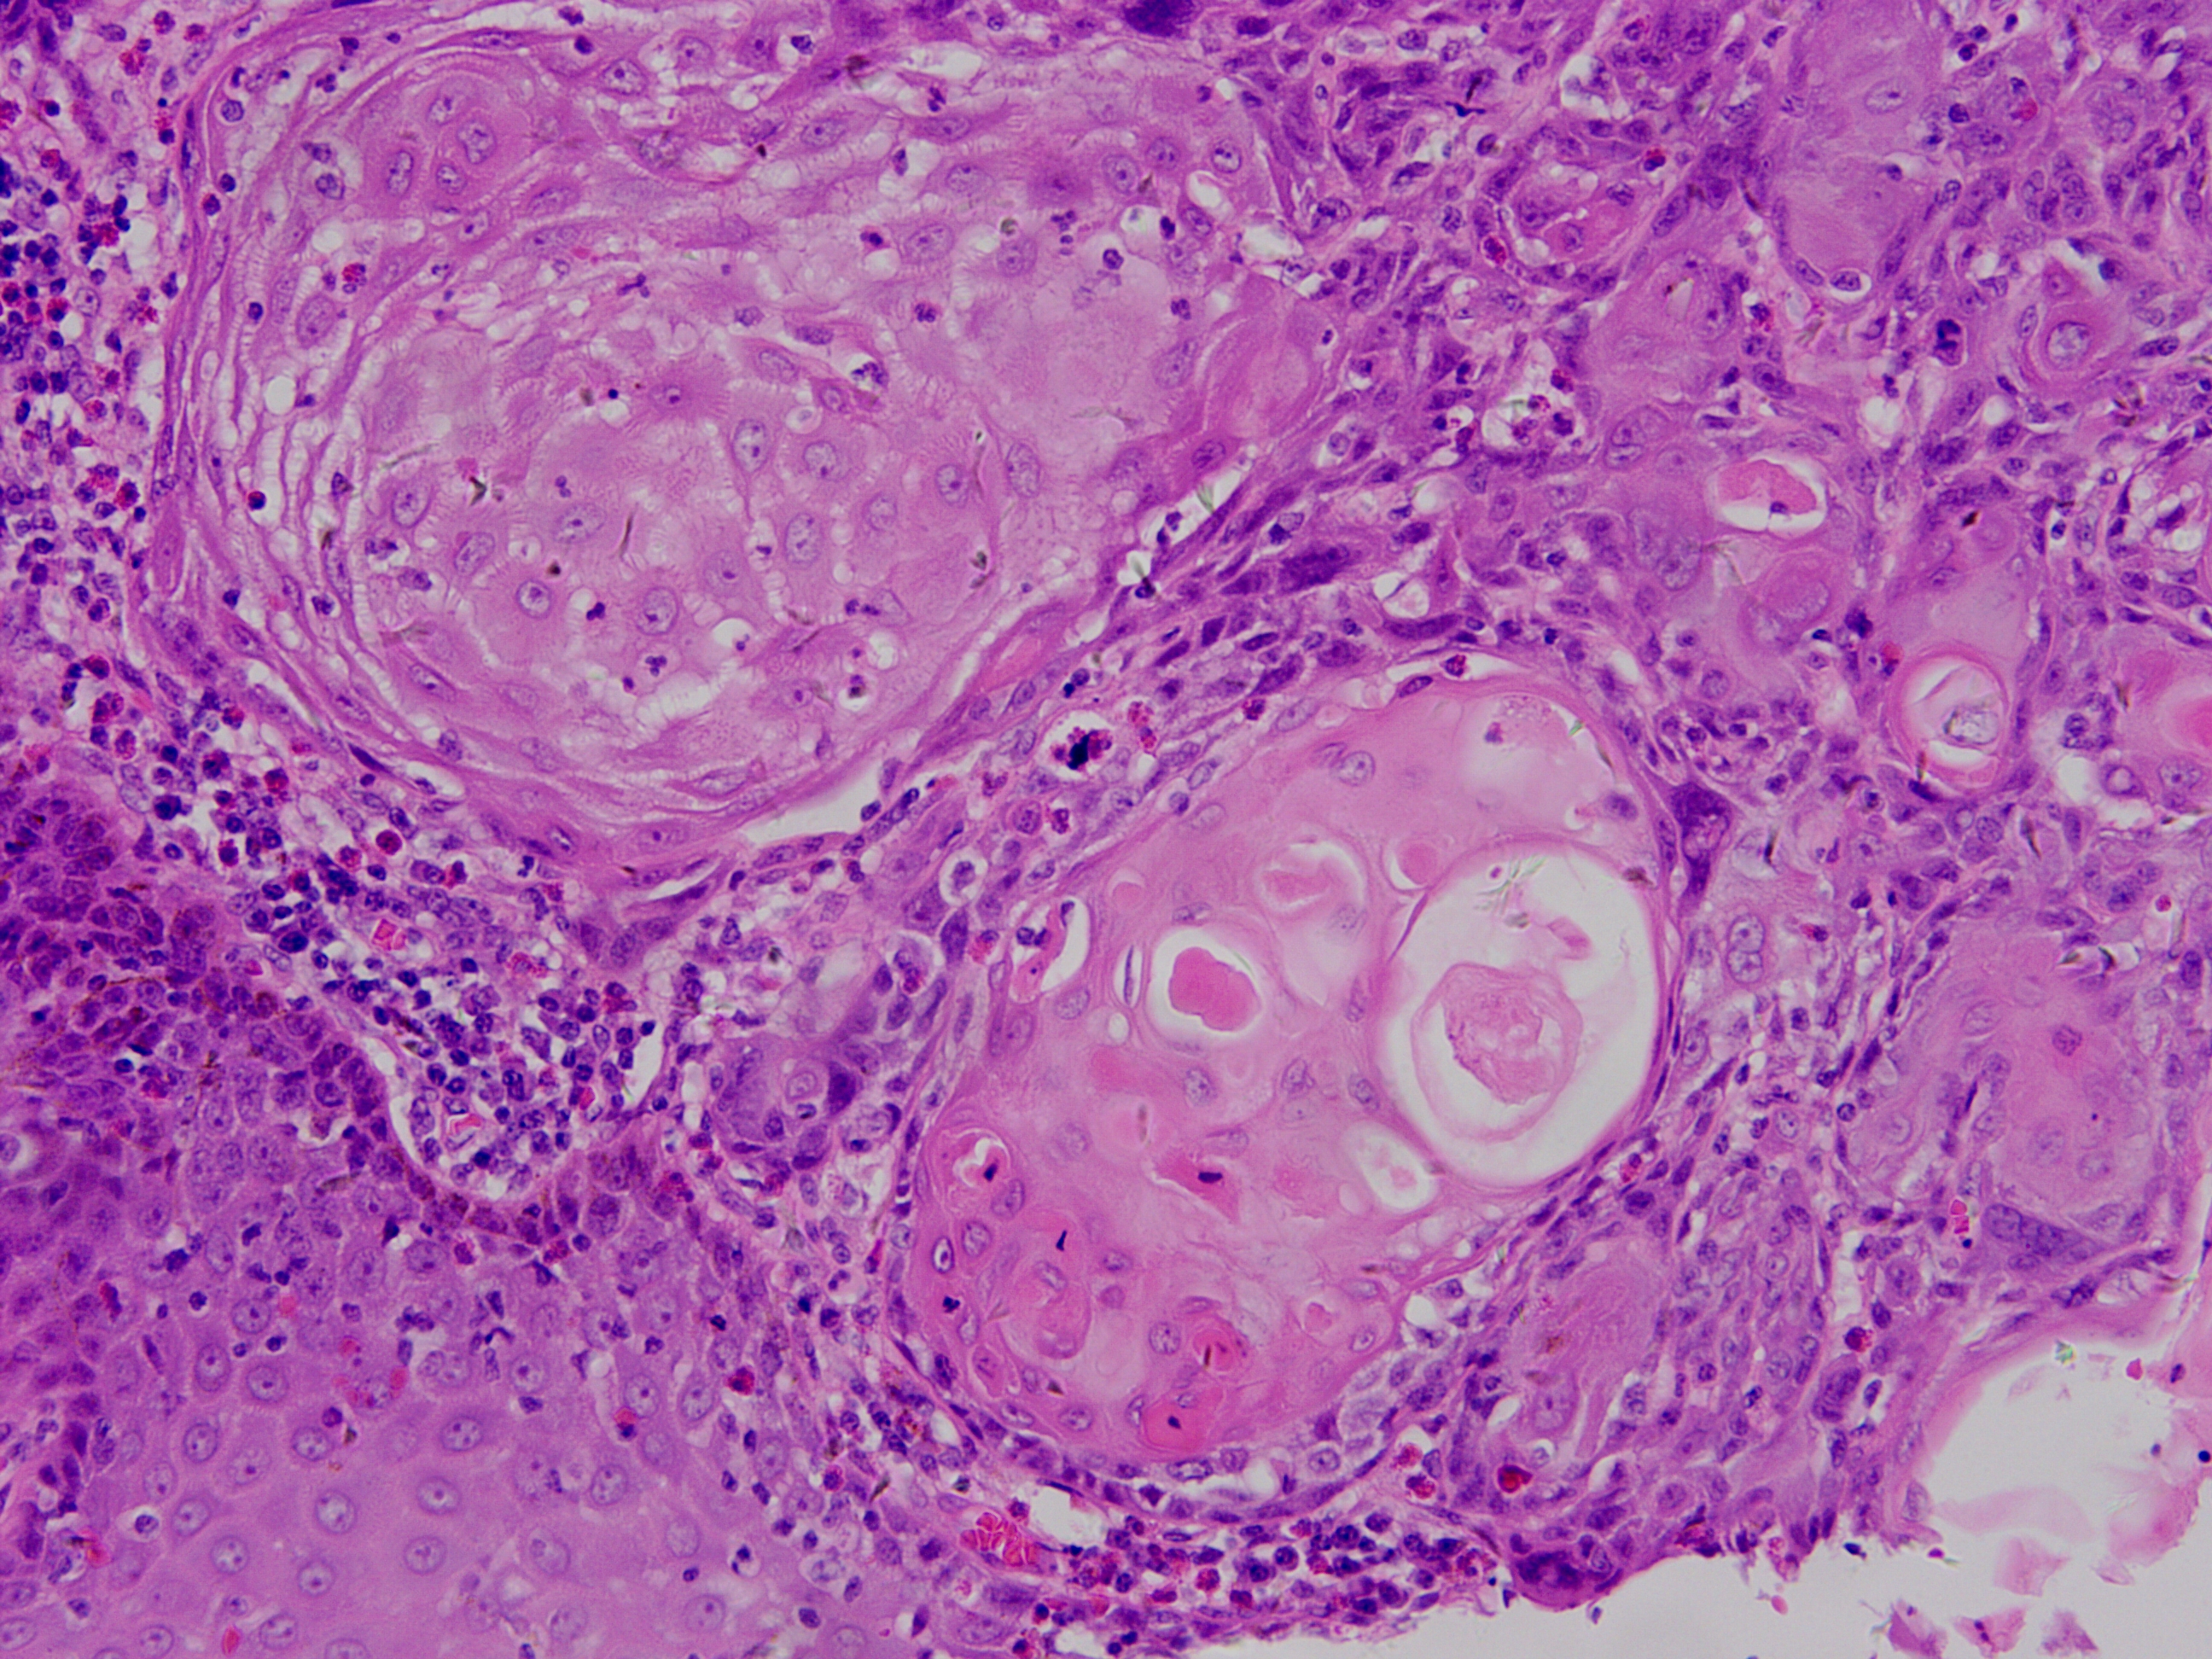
Above: original magnification x200.
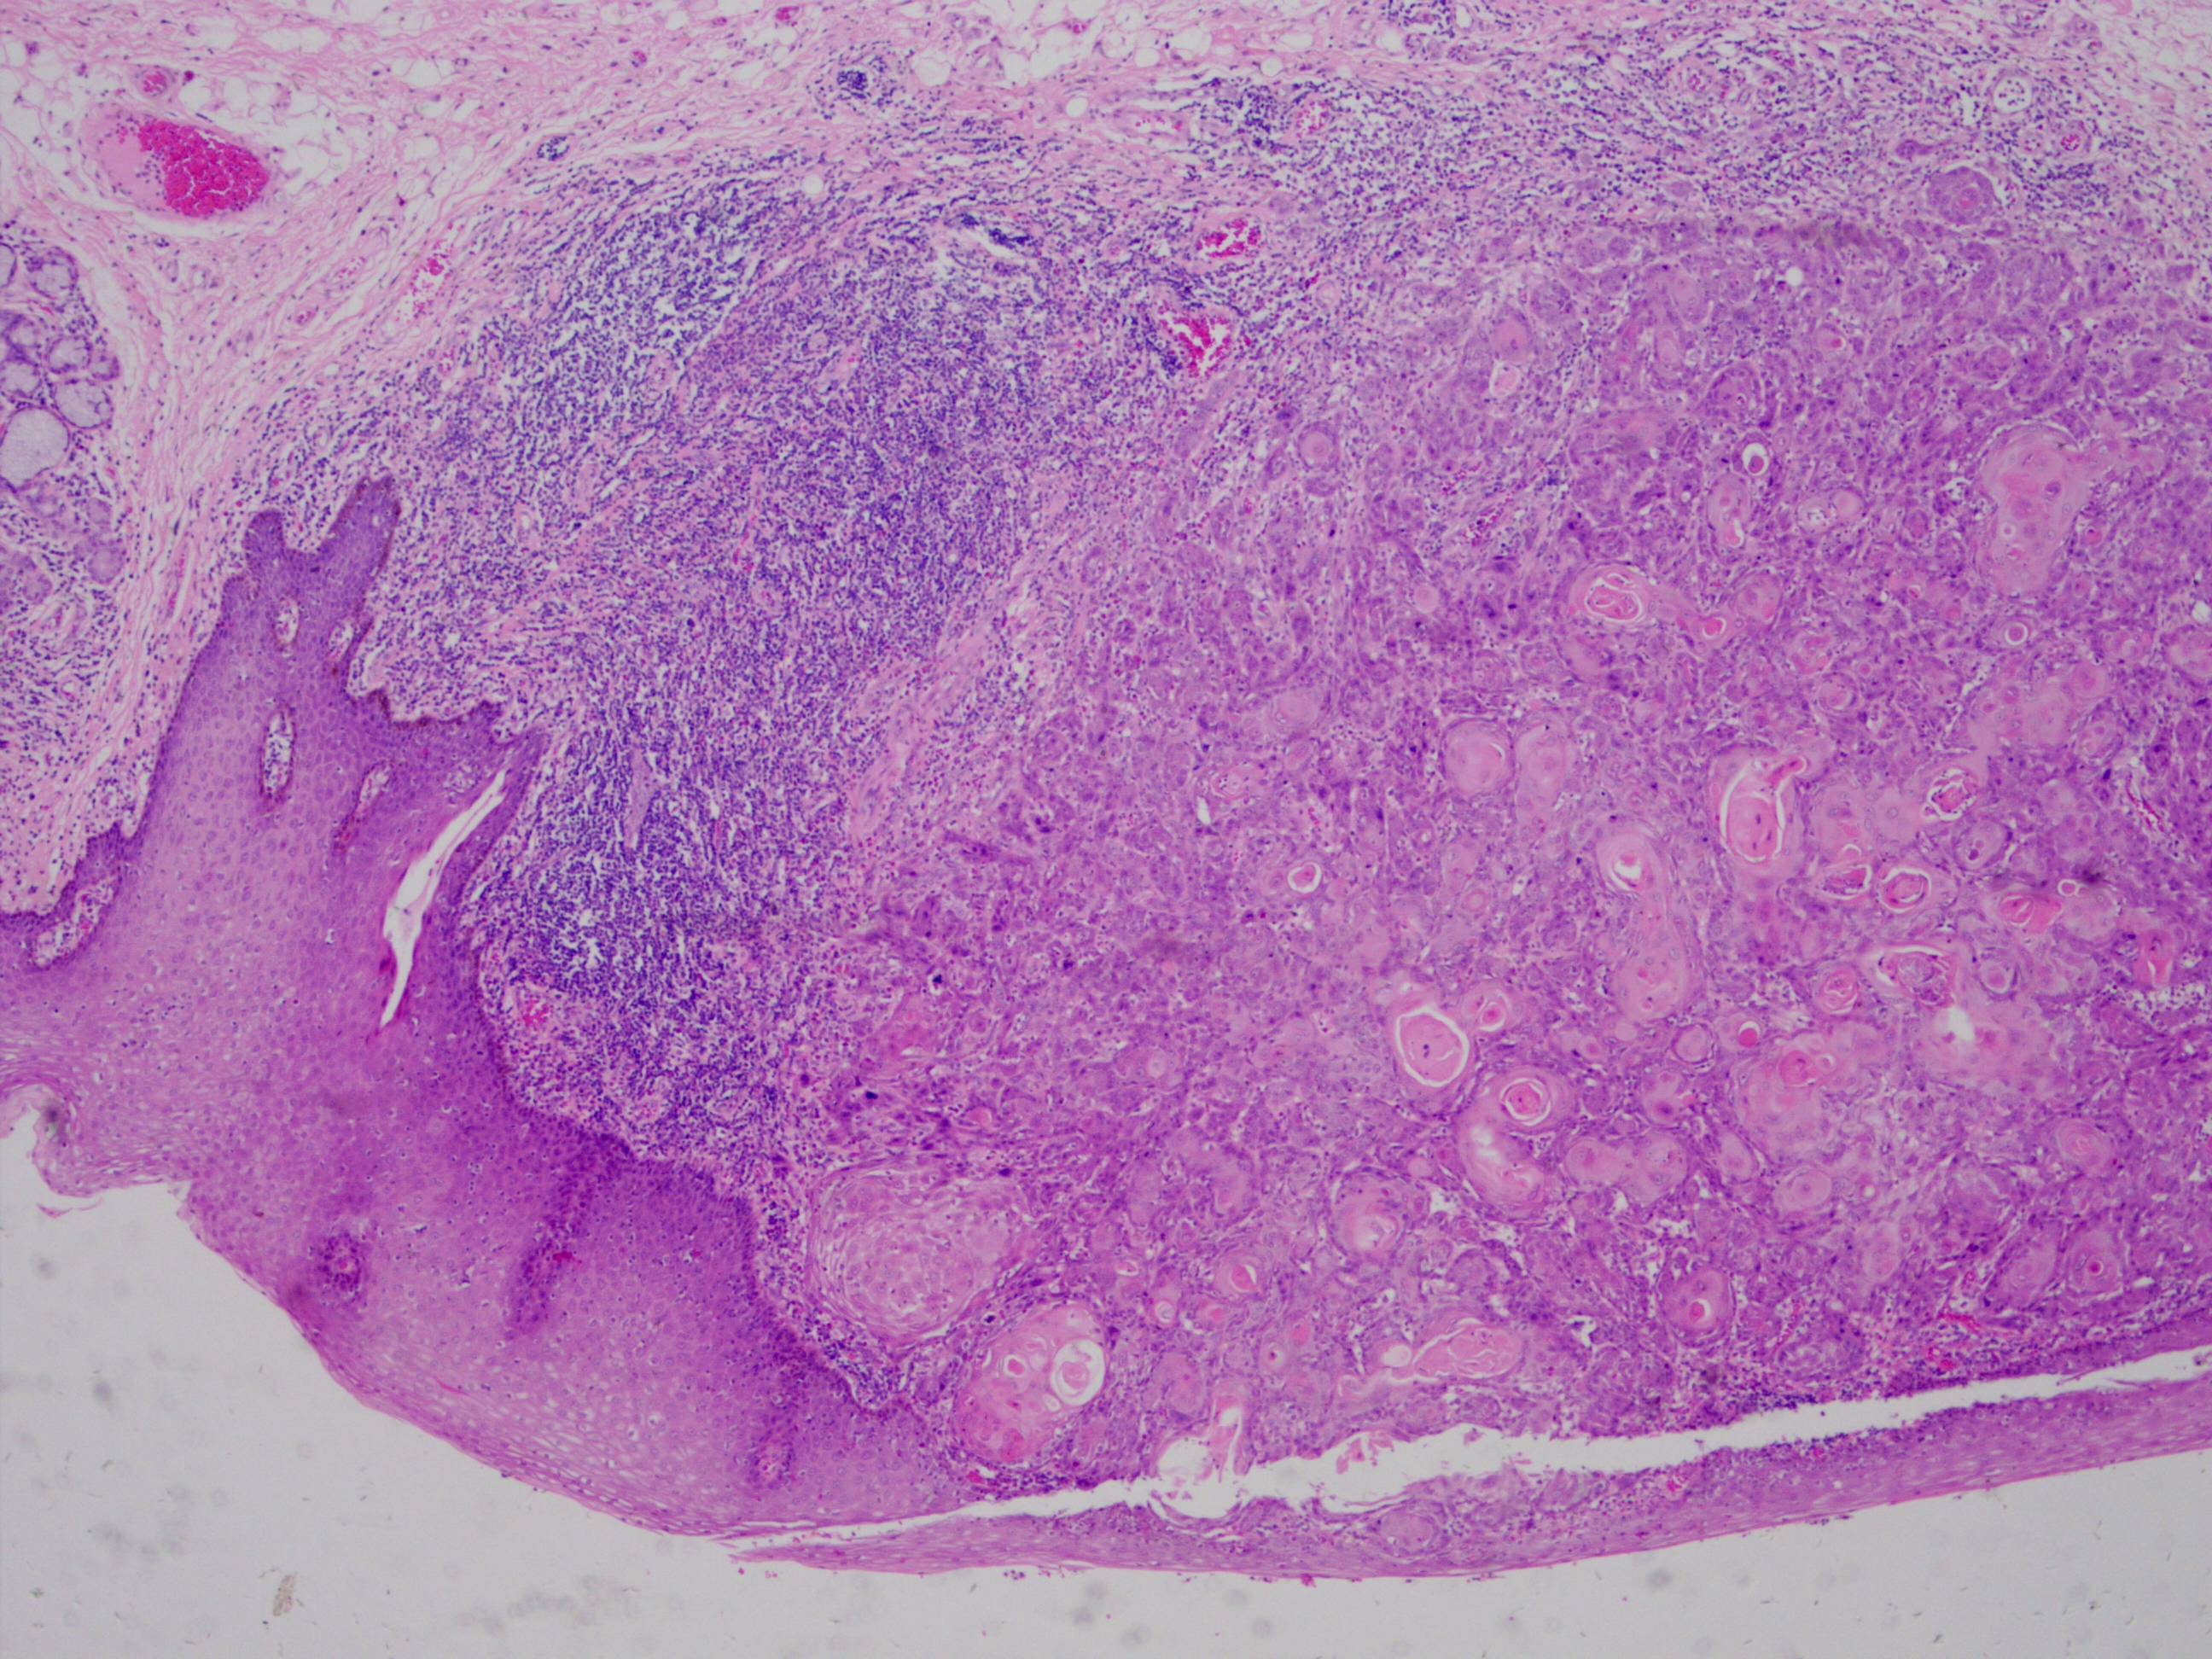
Above: original magnification x40.
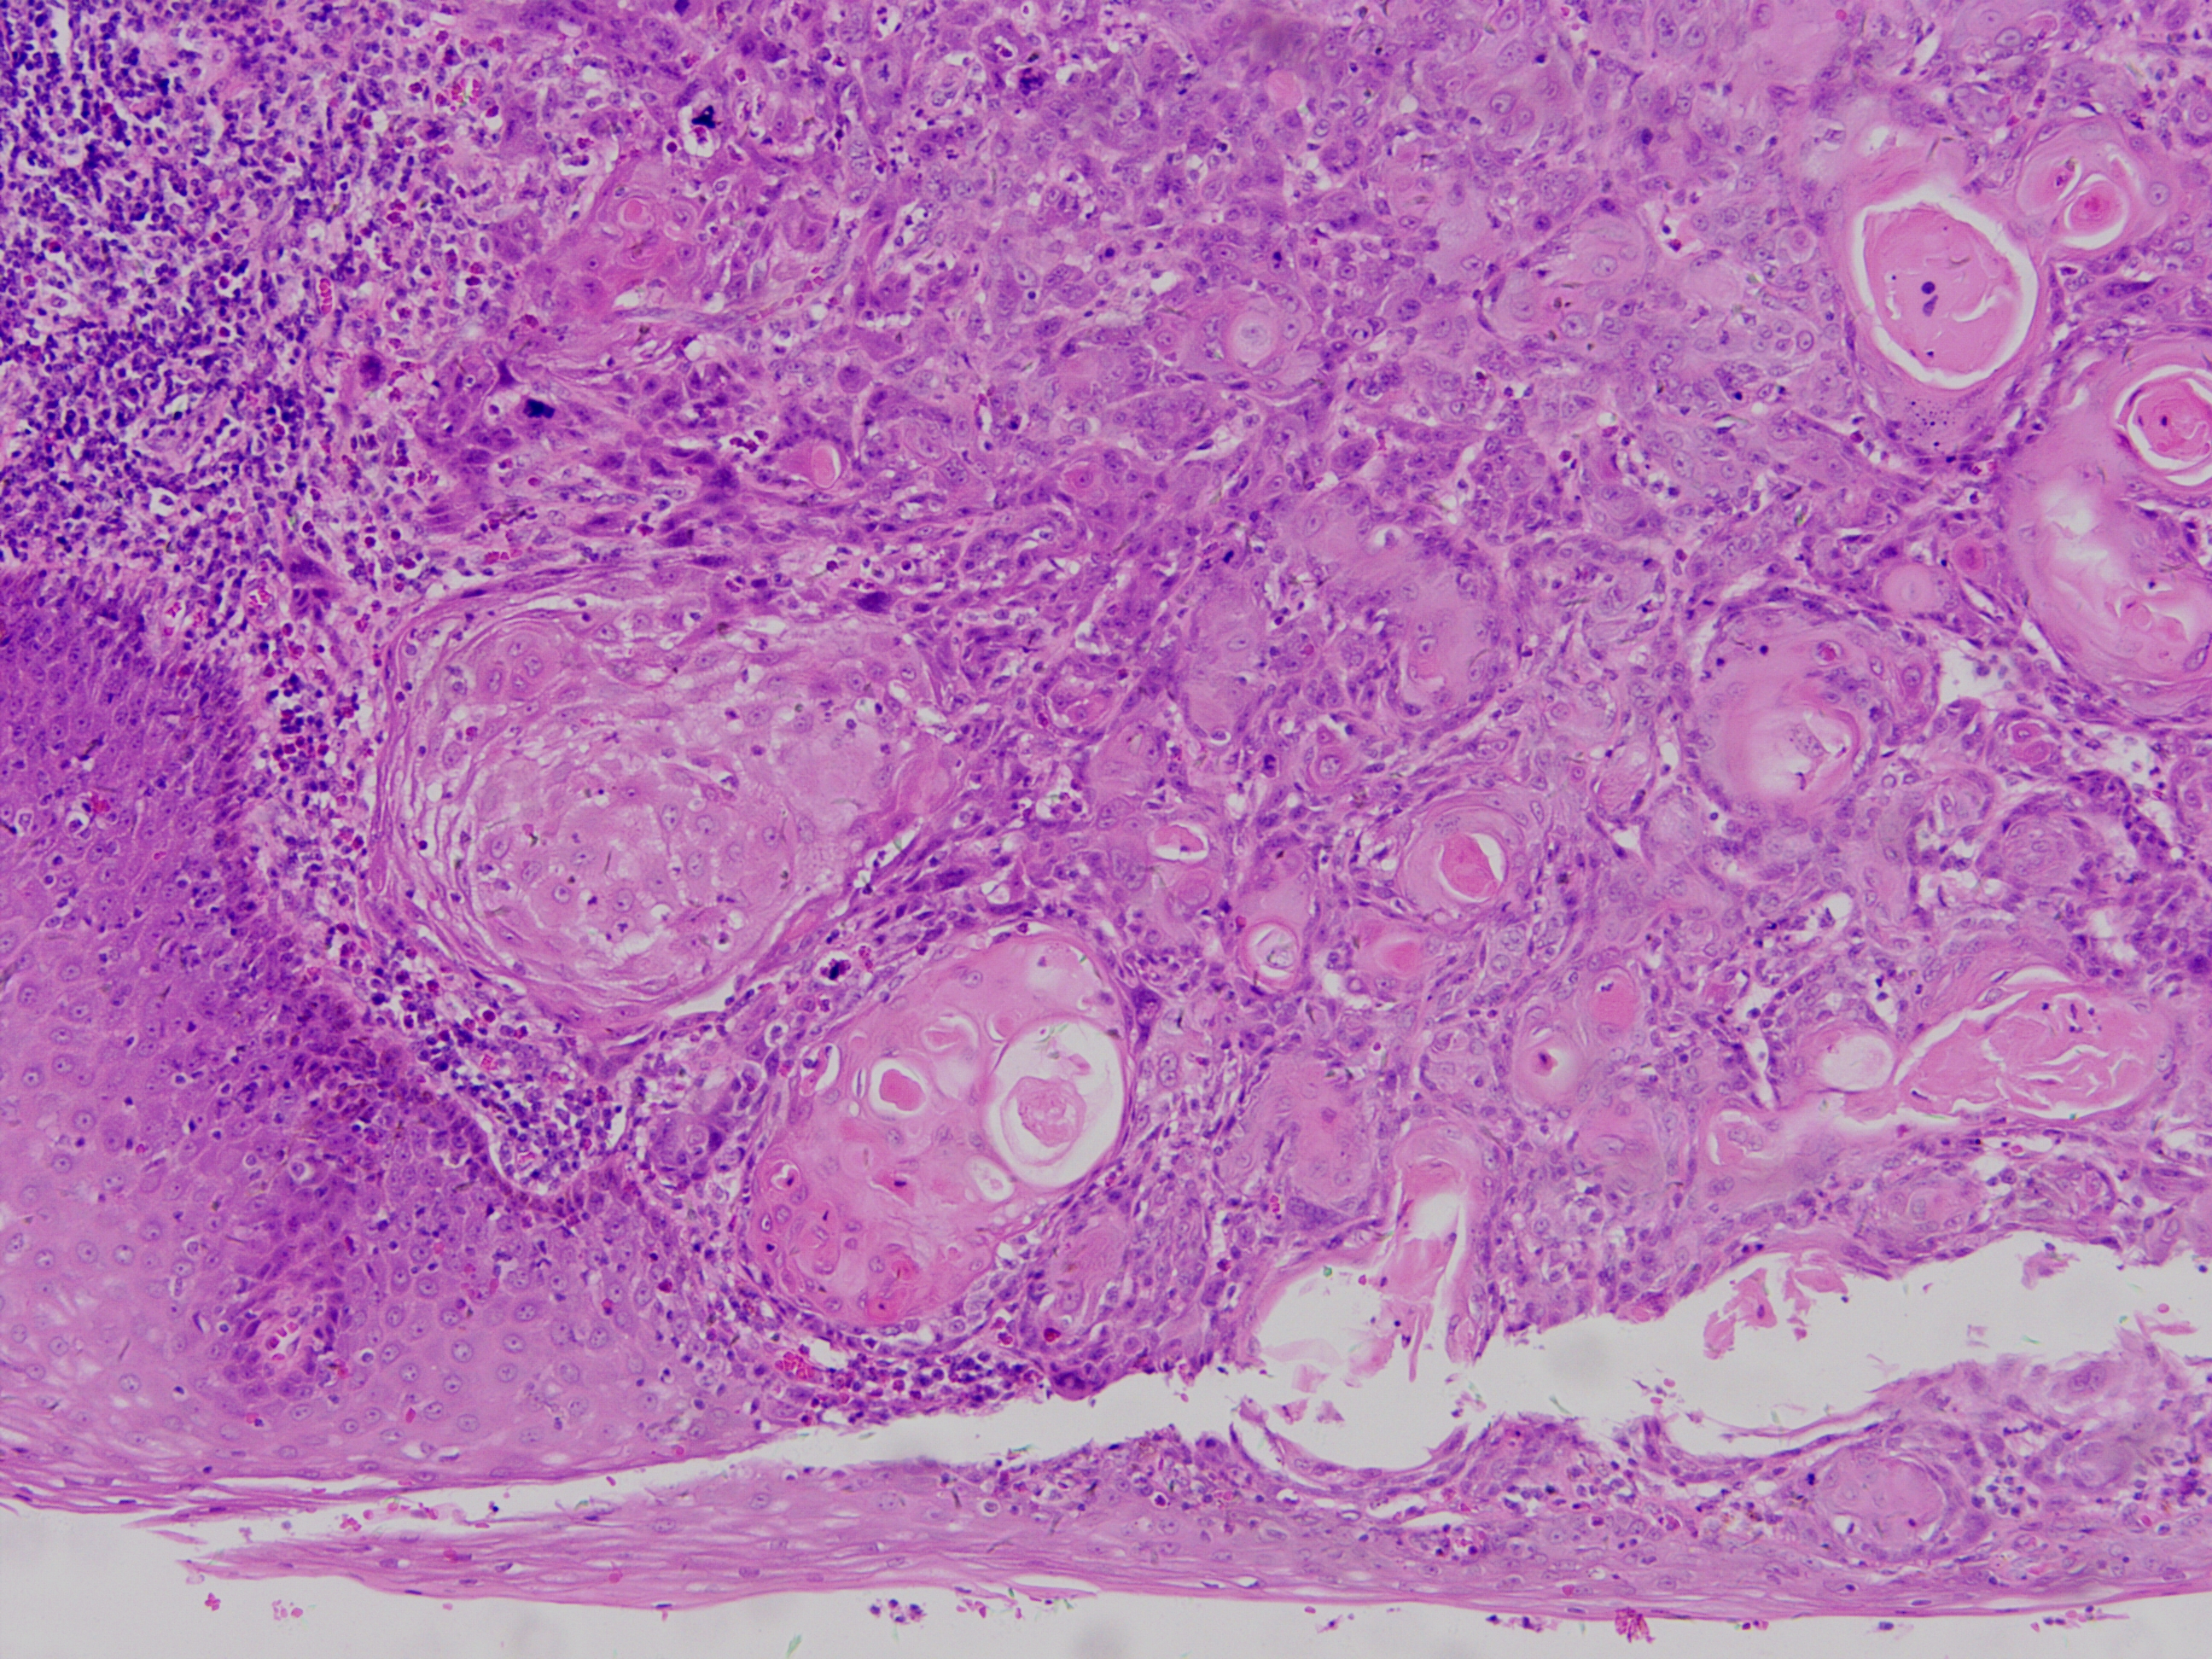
Above: original magnification x100.
Hematoxylin and eosin section from the floor of the mouth, with the tumor photographed through the microscope.
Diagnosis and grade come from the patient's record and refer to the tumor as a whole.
The recorded diagnosis is squamous cell carcinoma, well differentiated.